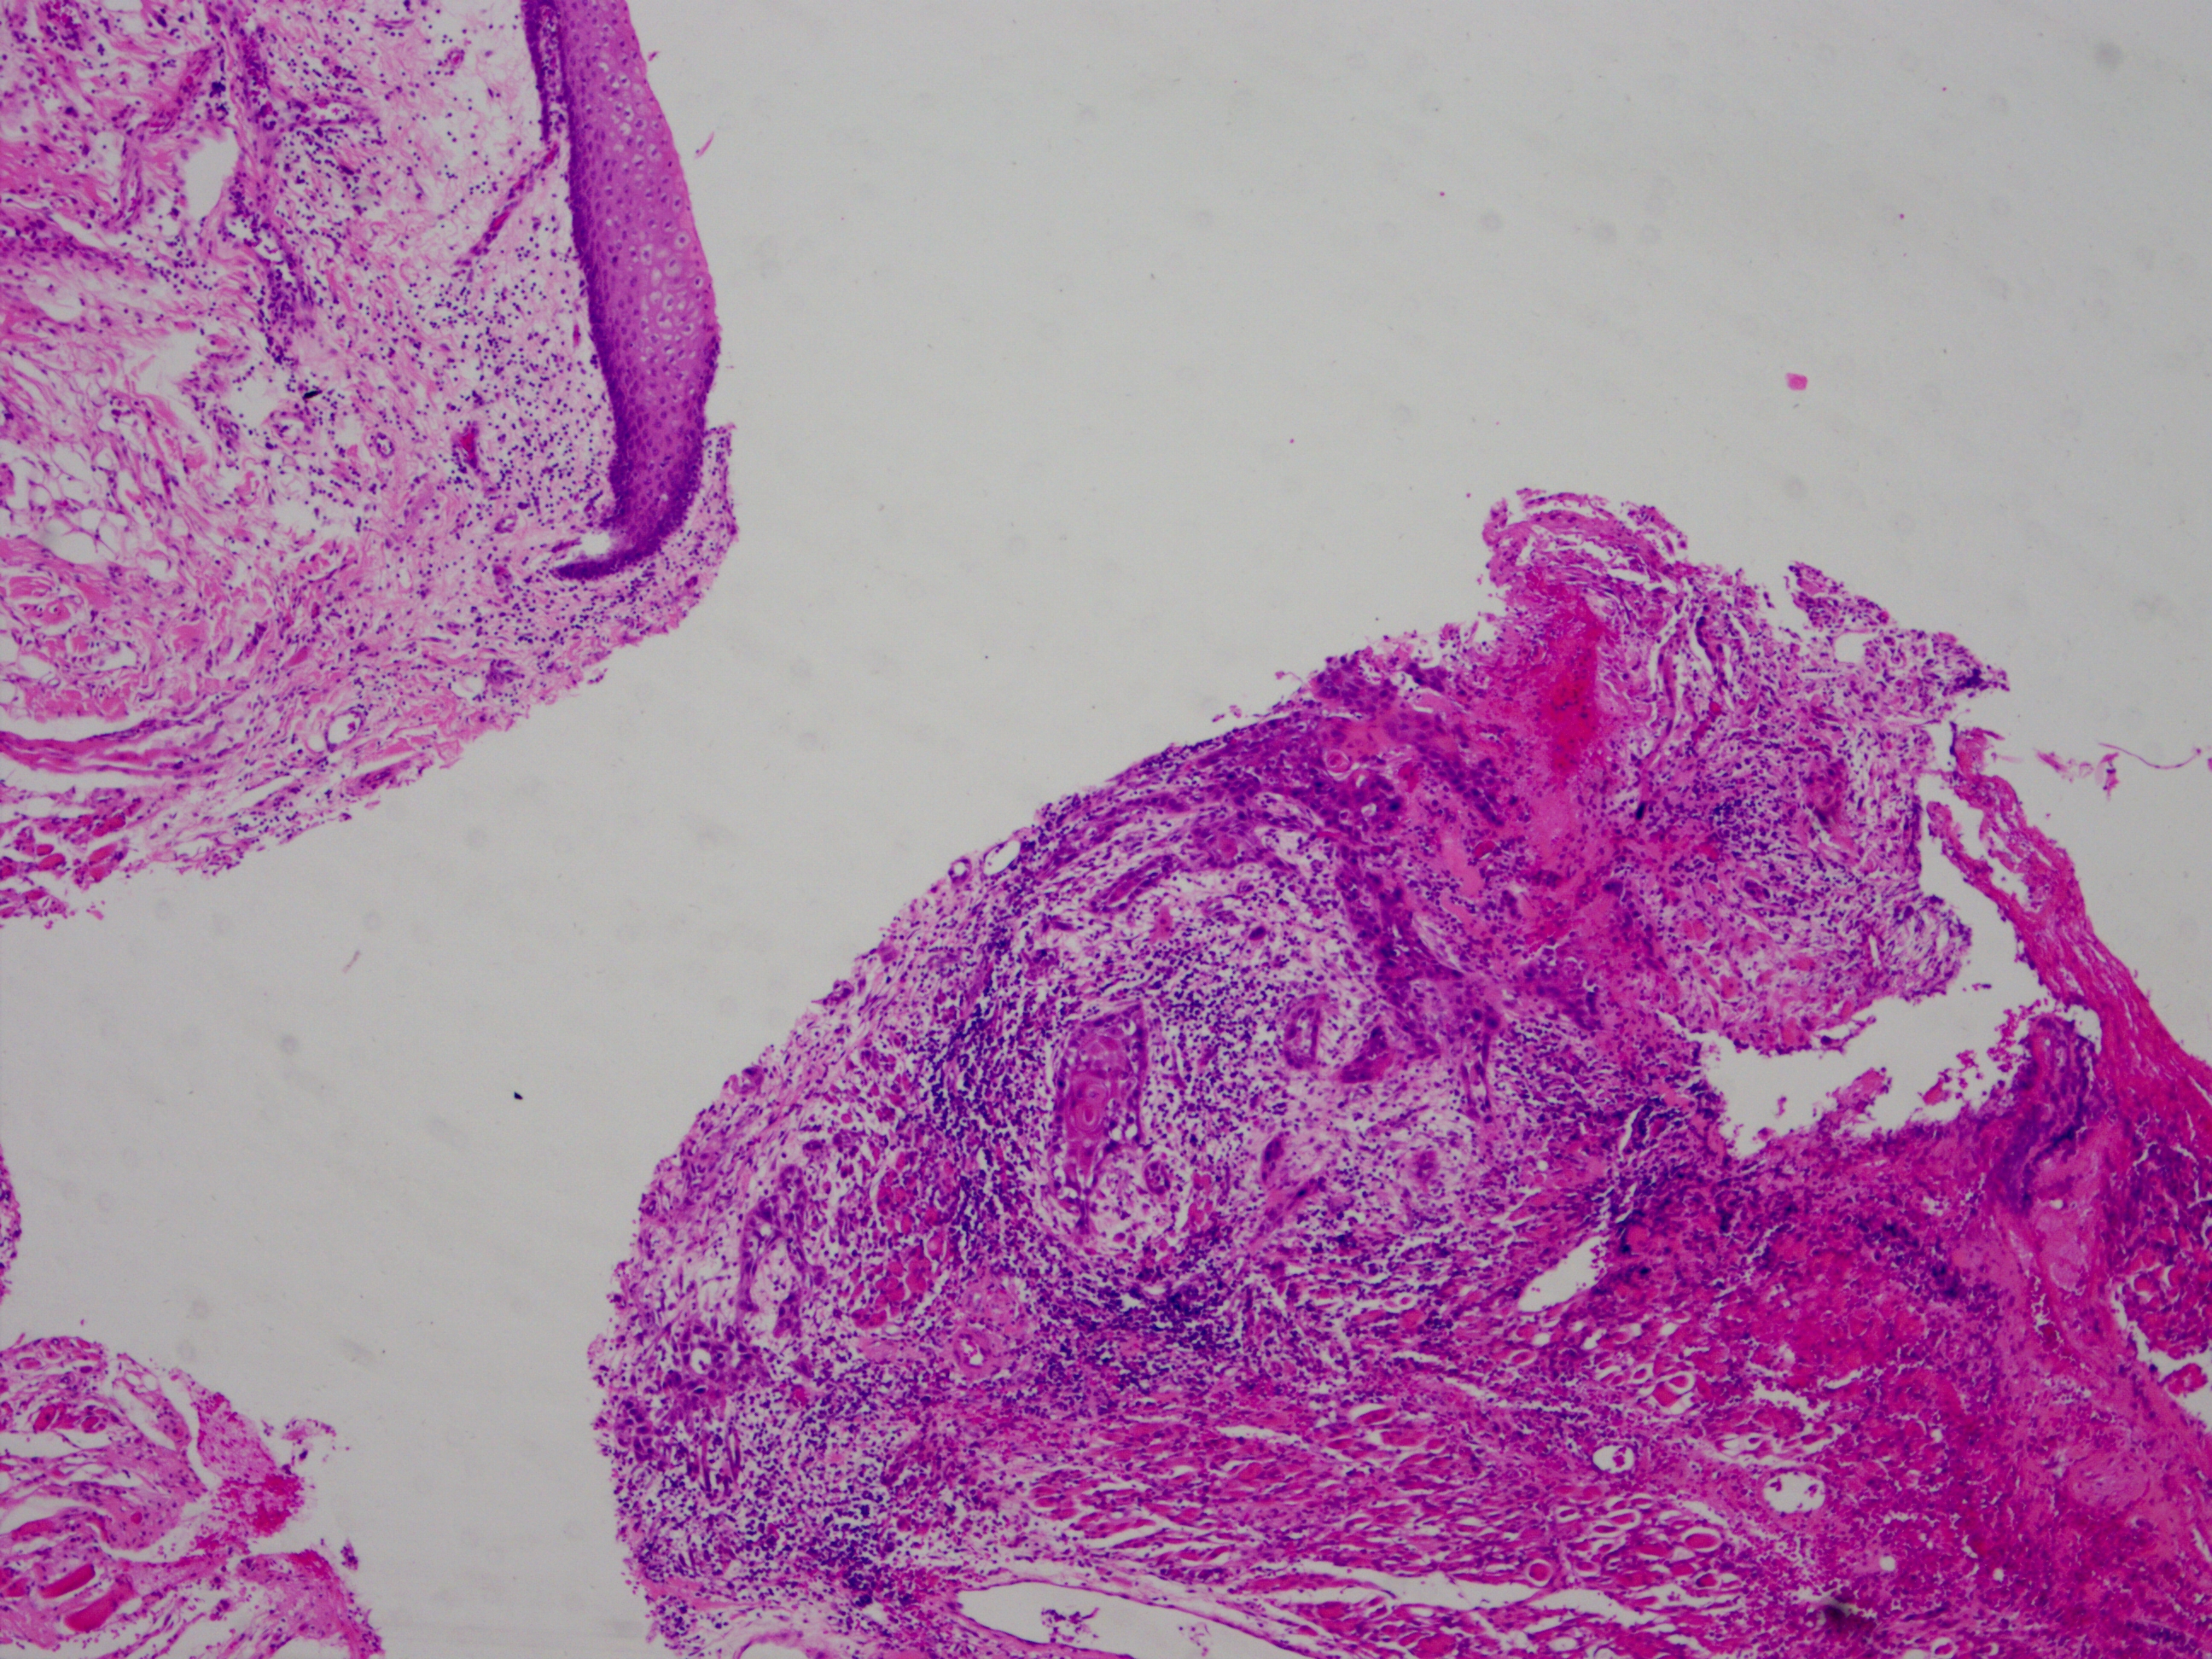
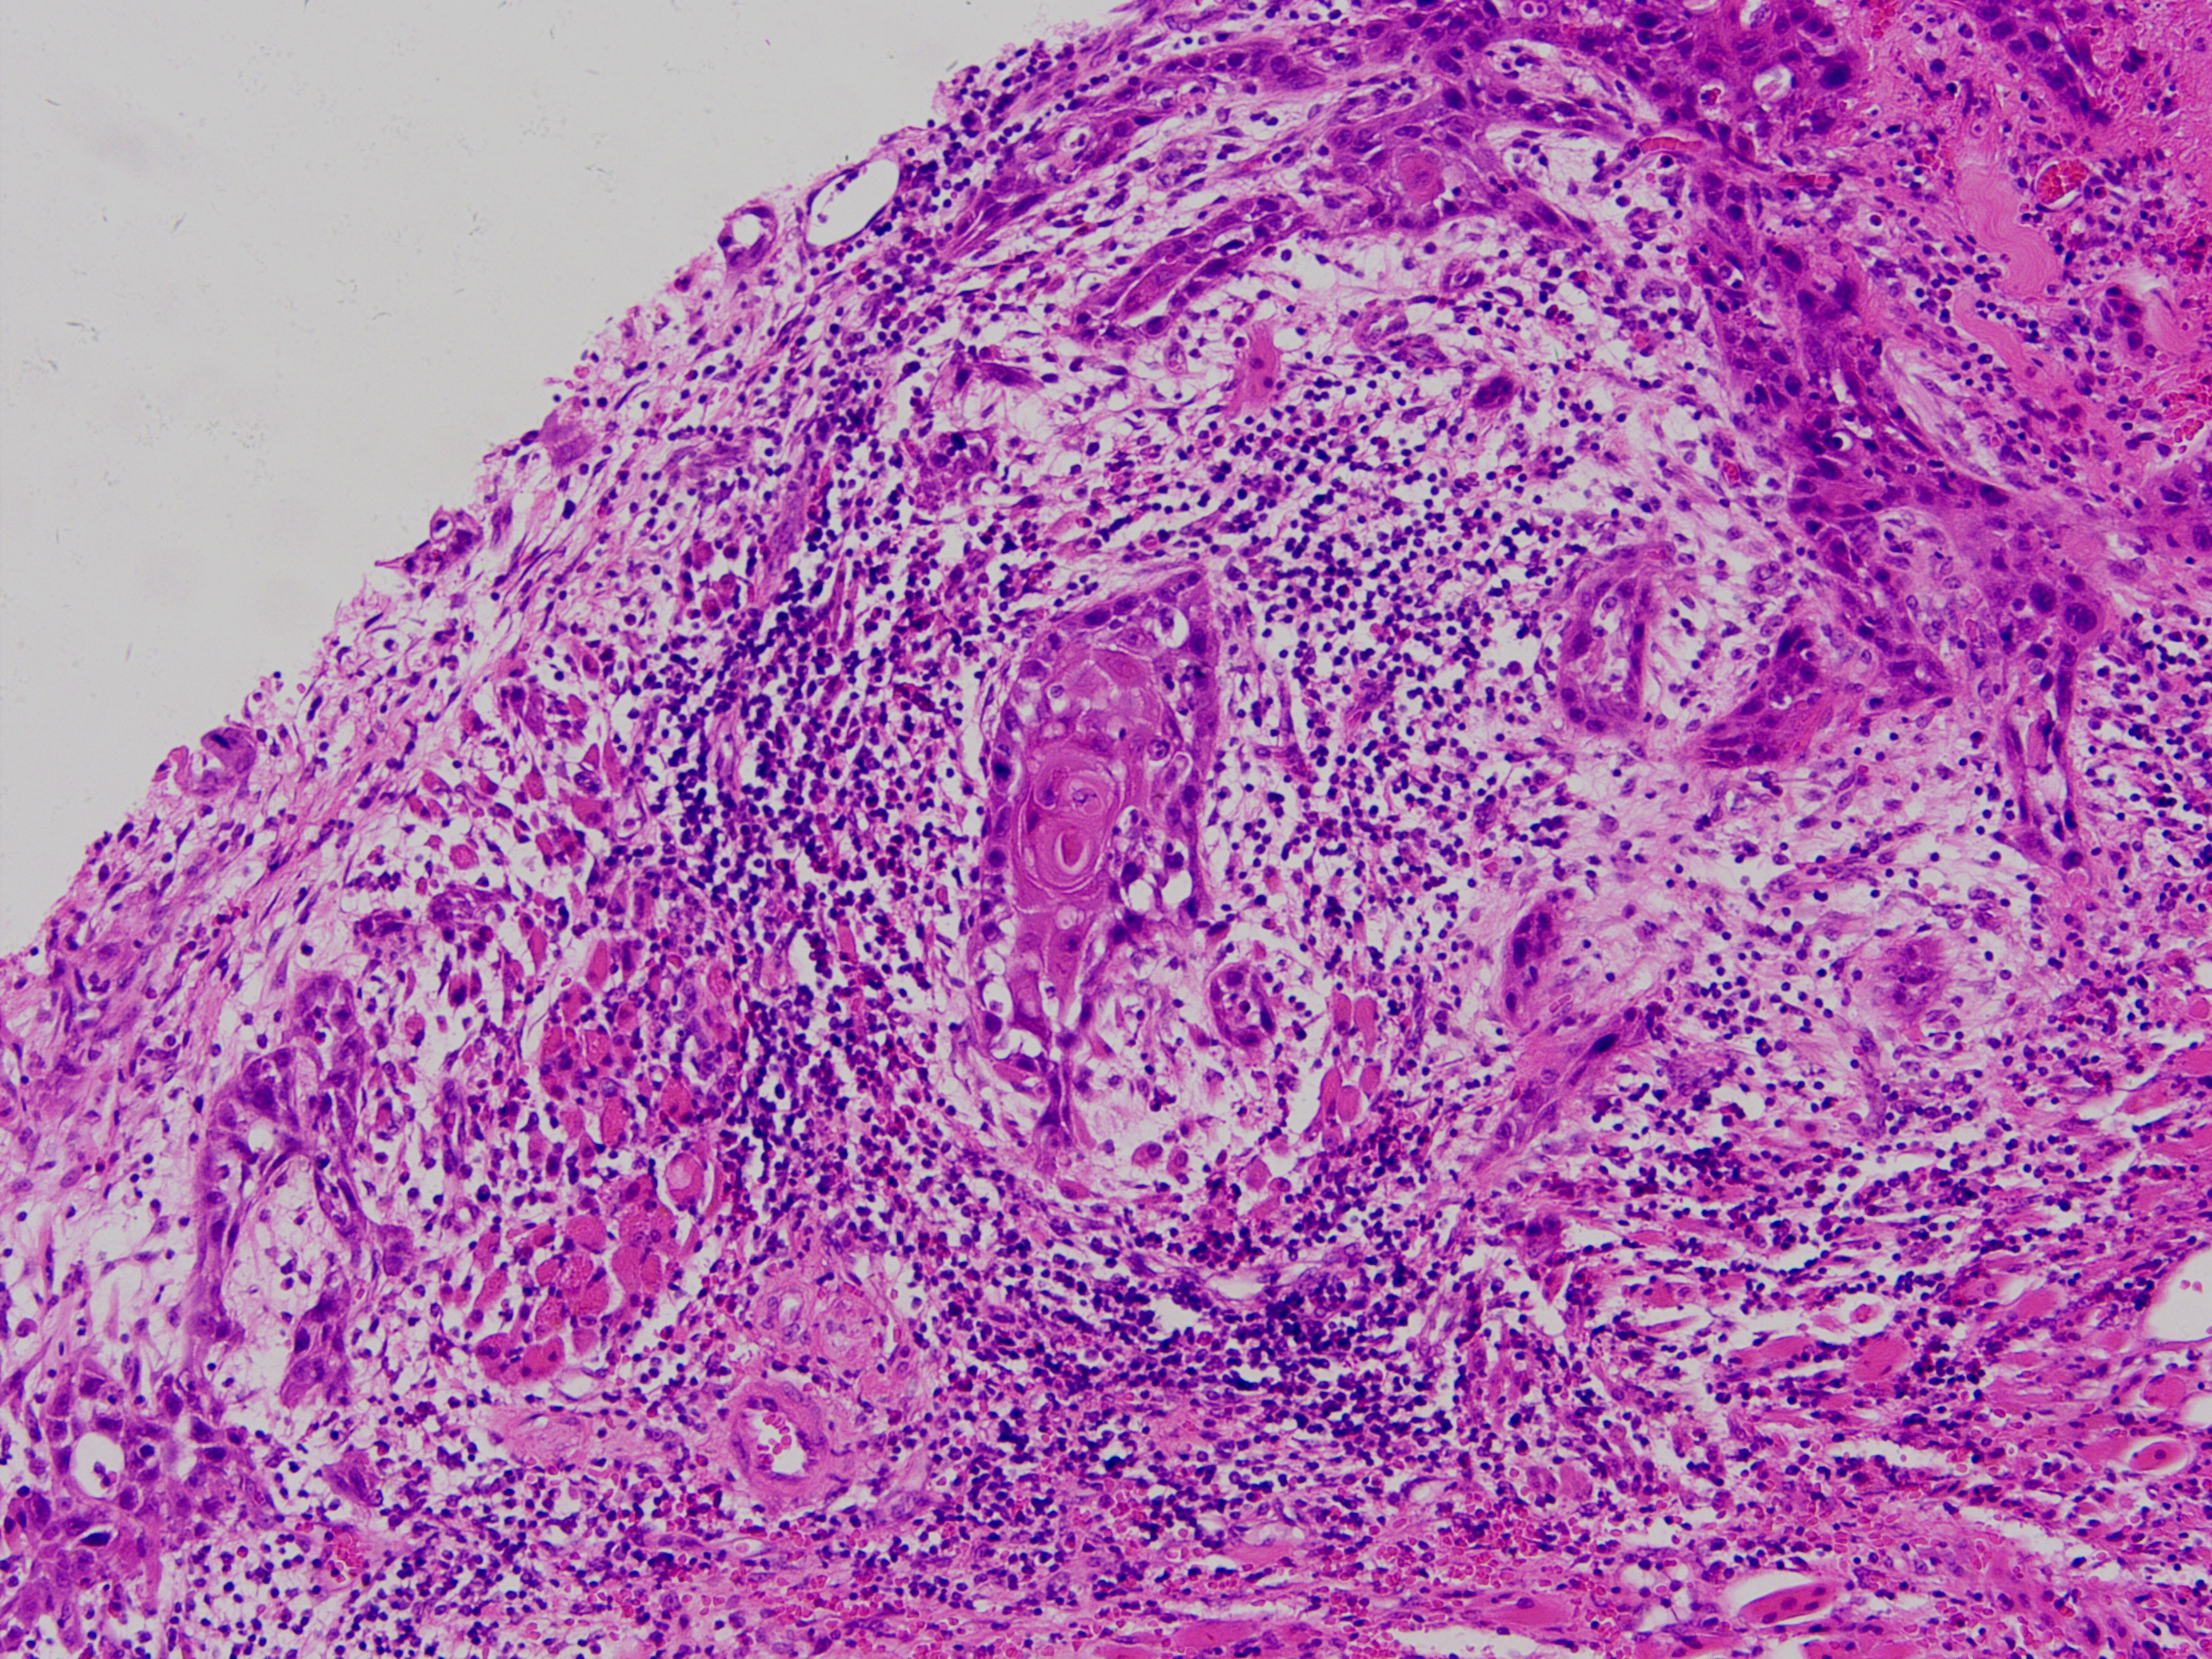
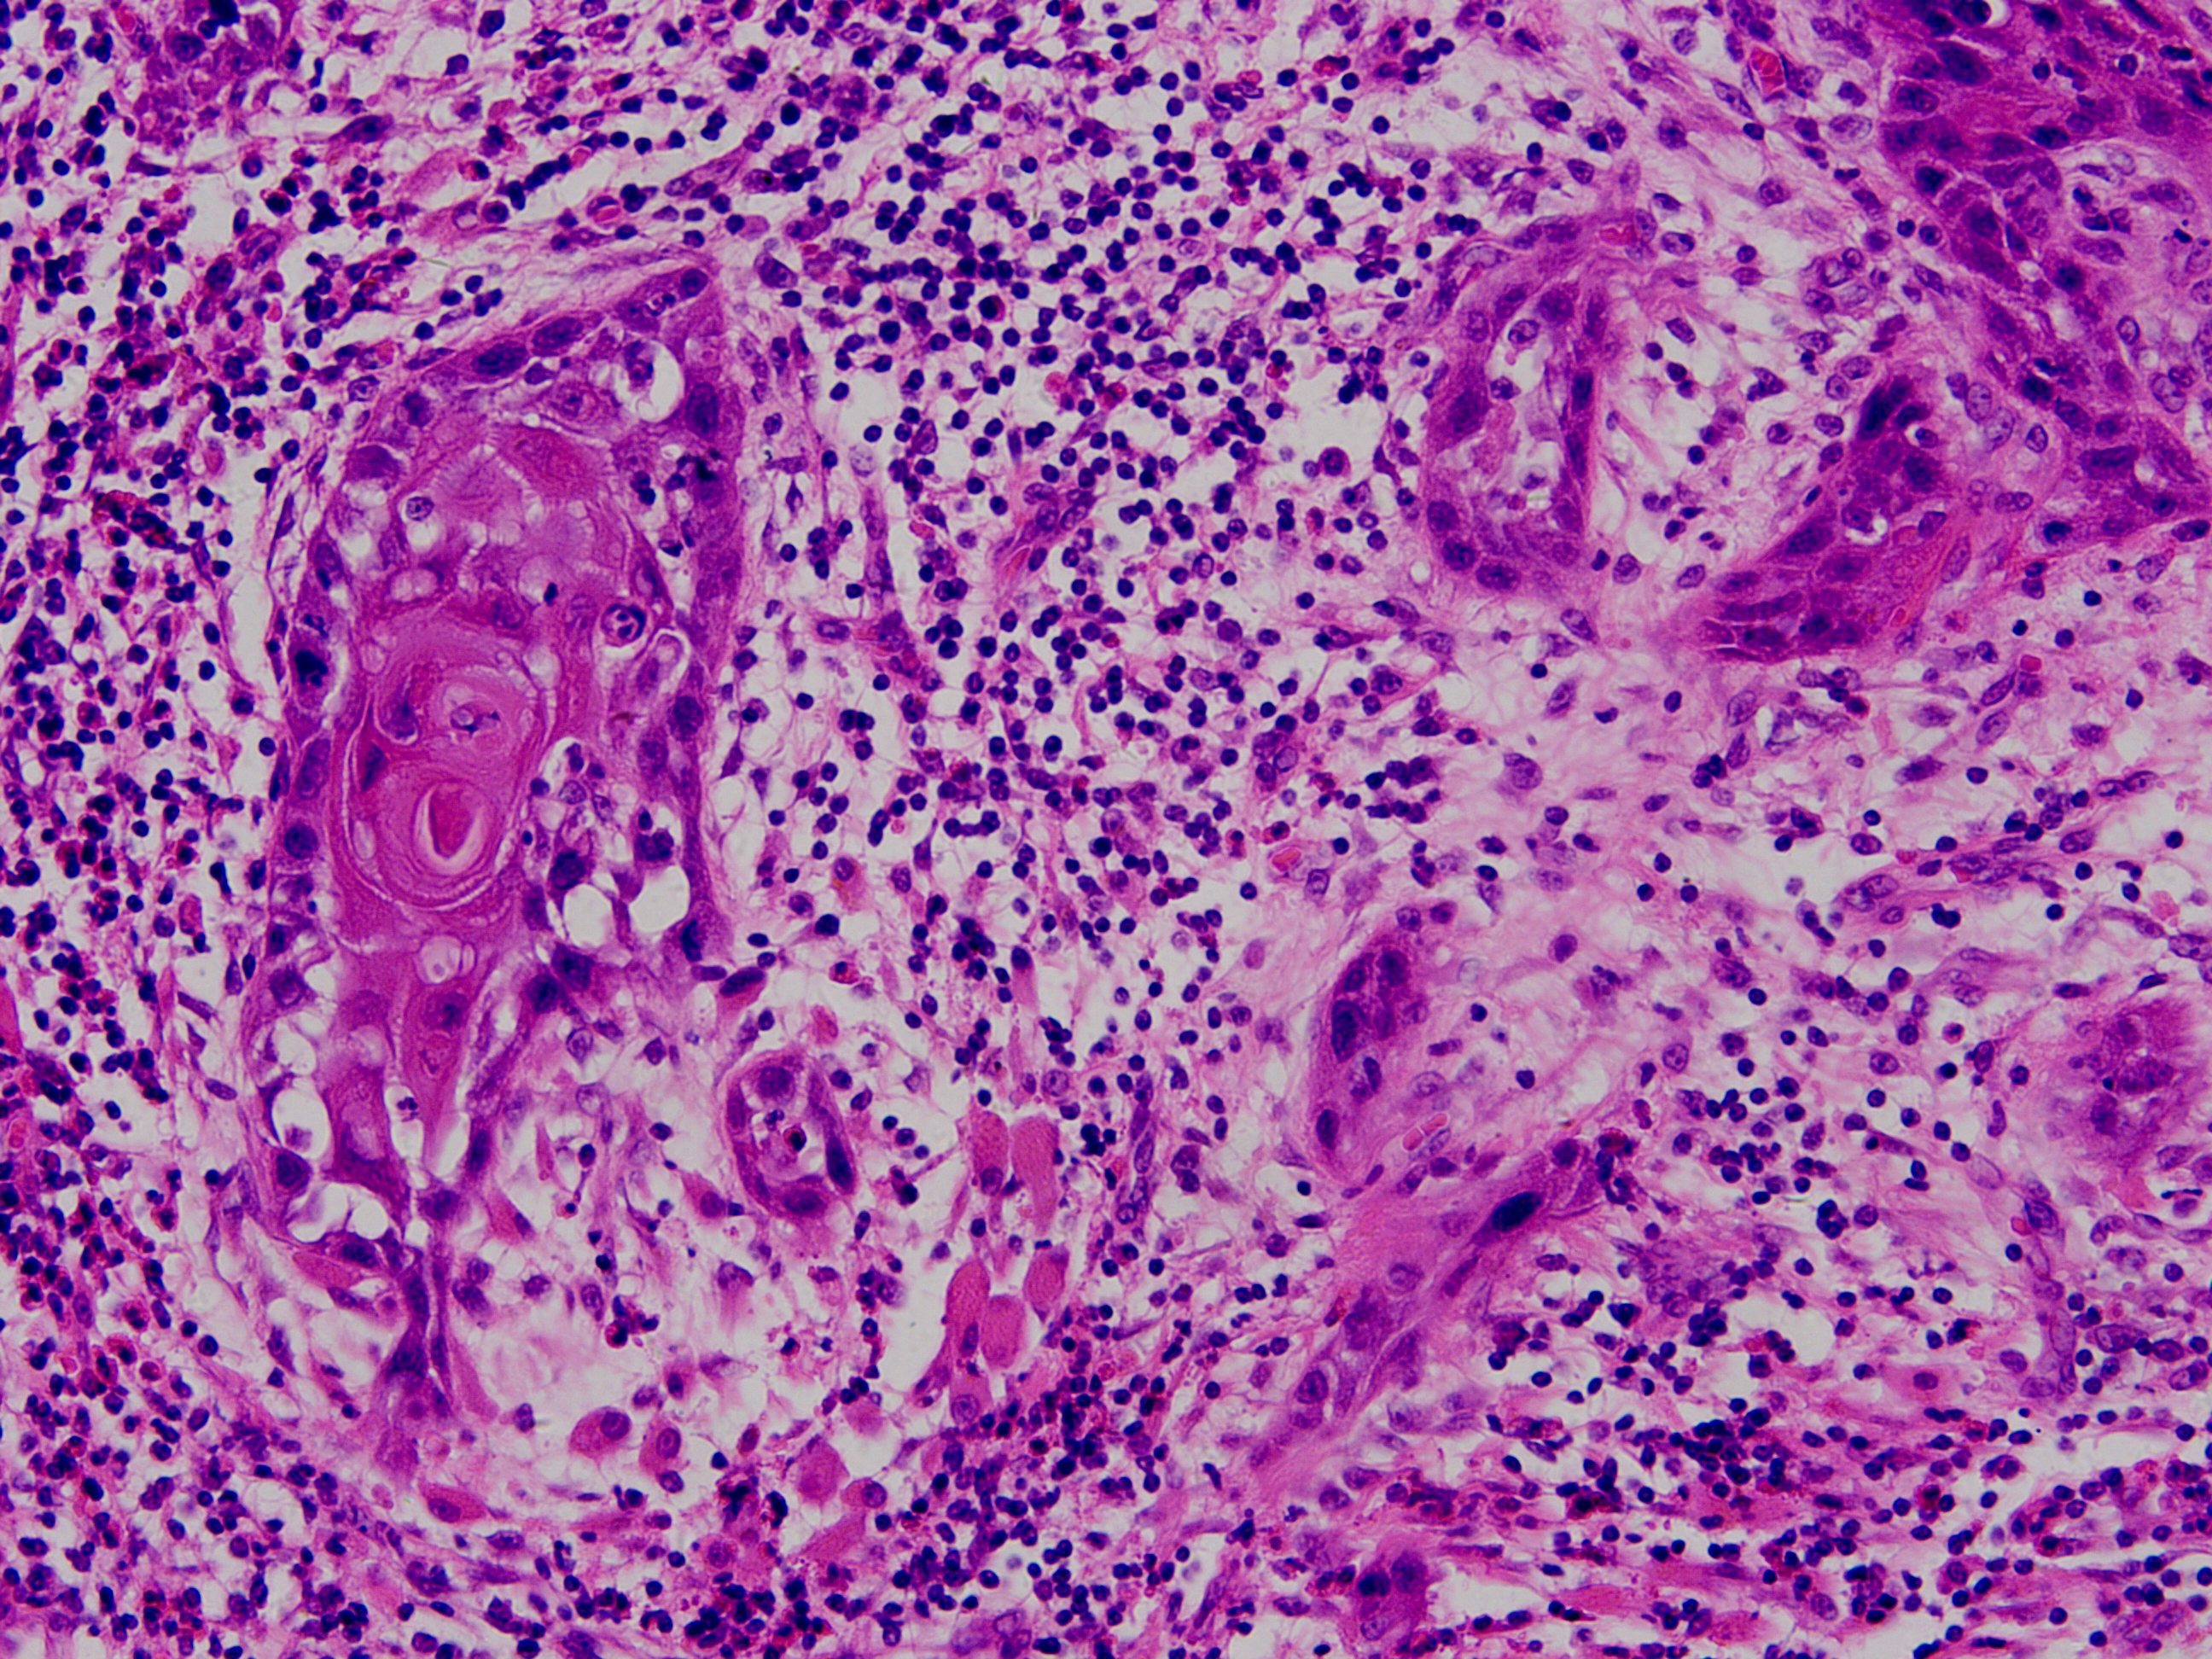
Three microscope photos at ×40, ×100 and ×200, in that order: a lesion removed from the tongue, stained with H&E, showing the tumor.
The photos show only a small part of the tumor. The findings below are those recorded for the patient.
{
  "diagnosis": "squamous cell carcinoma",
  "differentiation": "moderately differentiated",
  "recorded_in_chart": {
    "vascular_invasion": false,
    "perineural_invasion": false,
    "lymph_node_metastasis": false,
    "resection_margin": "clear of tumor"
  }
}